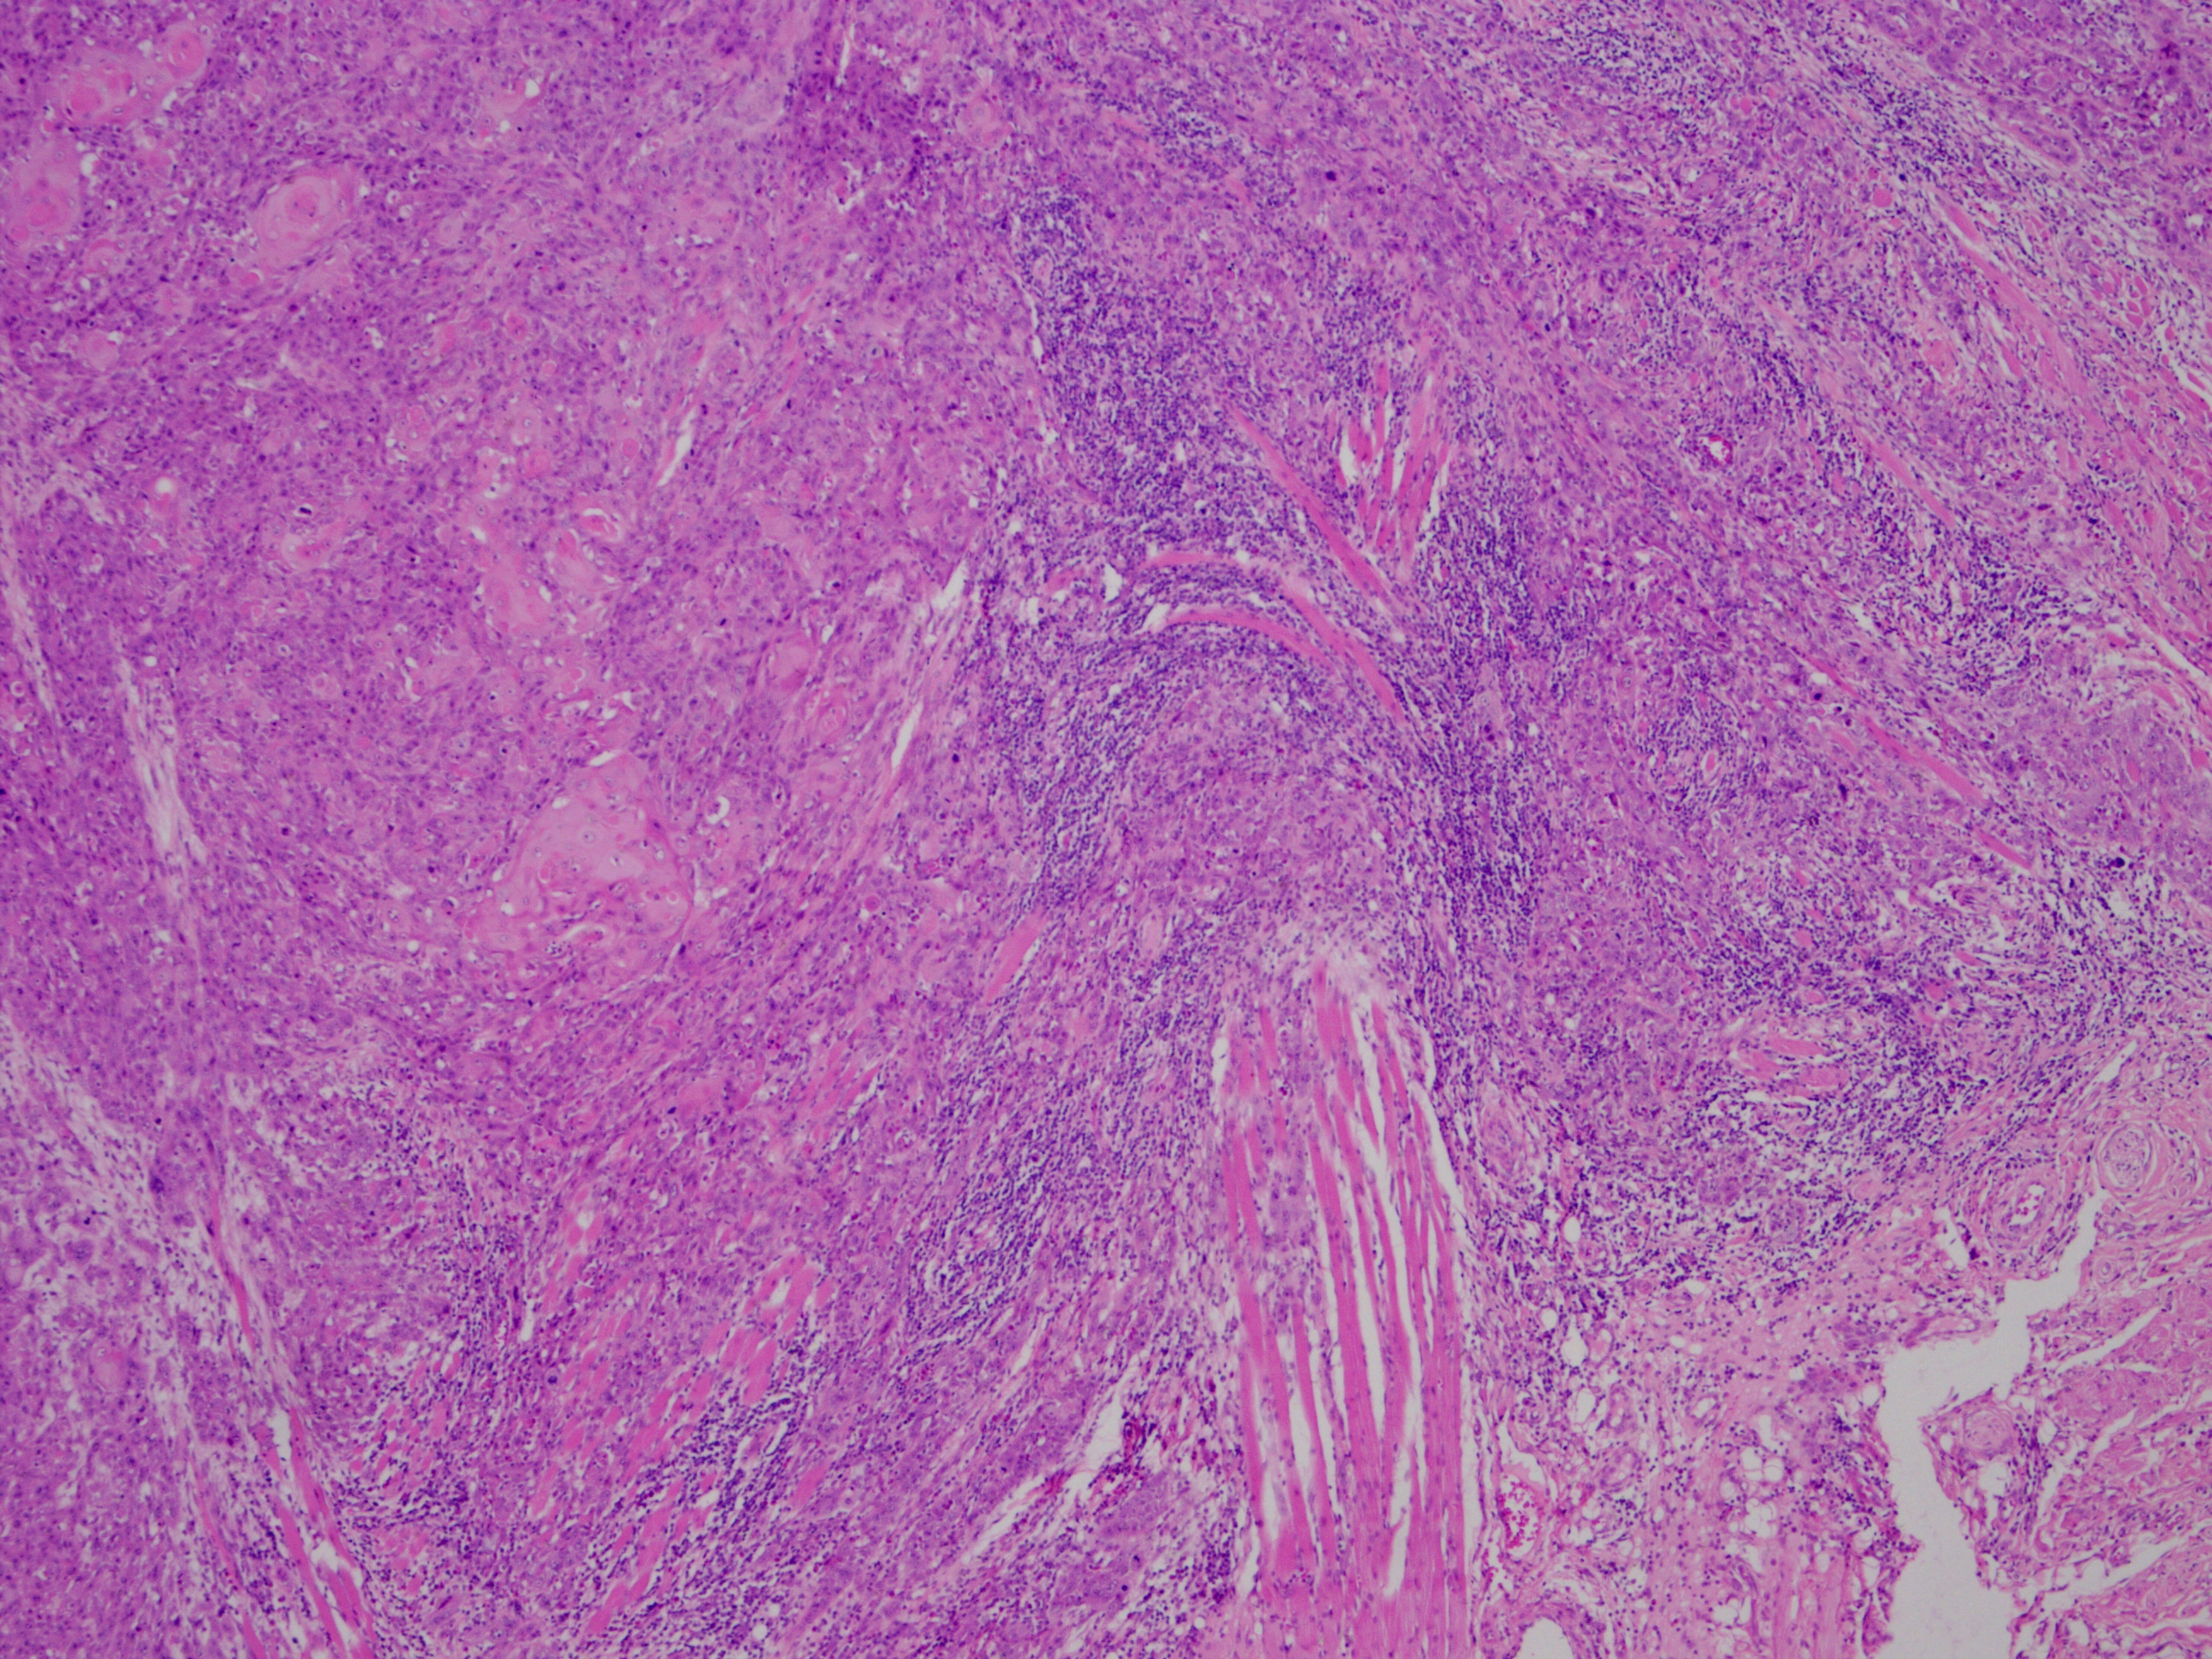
View 1: 4× objective.
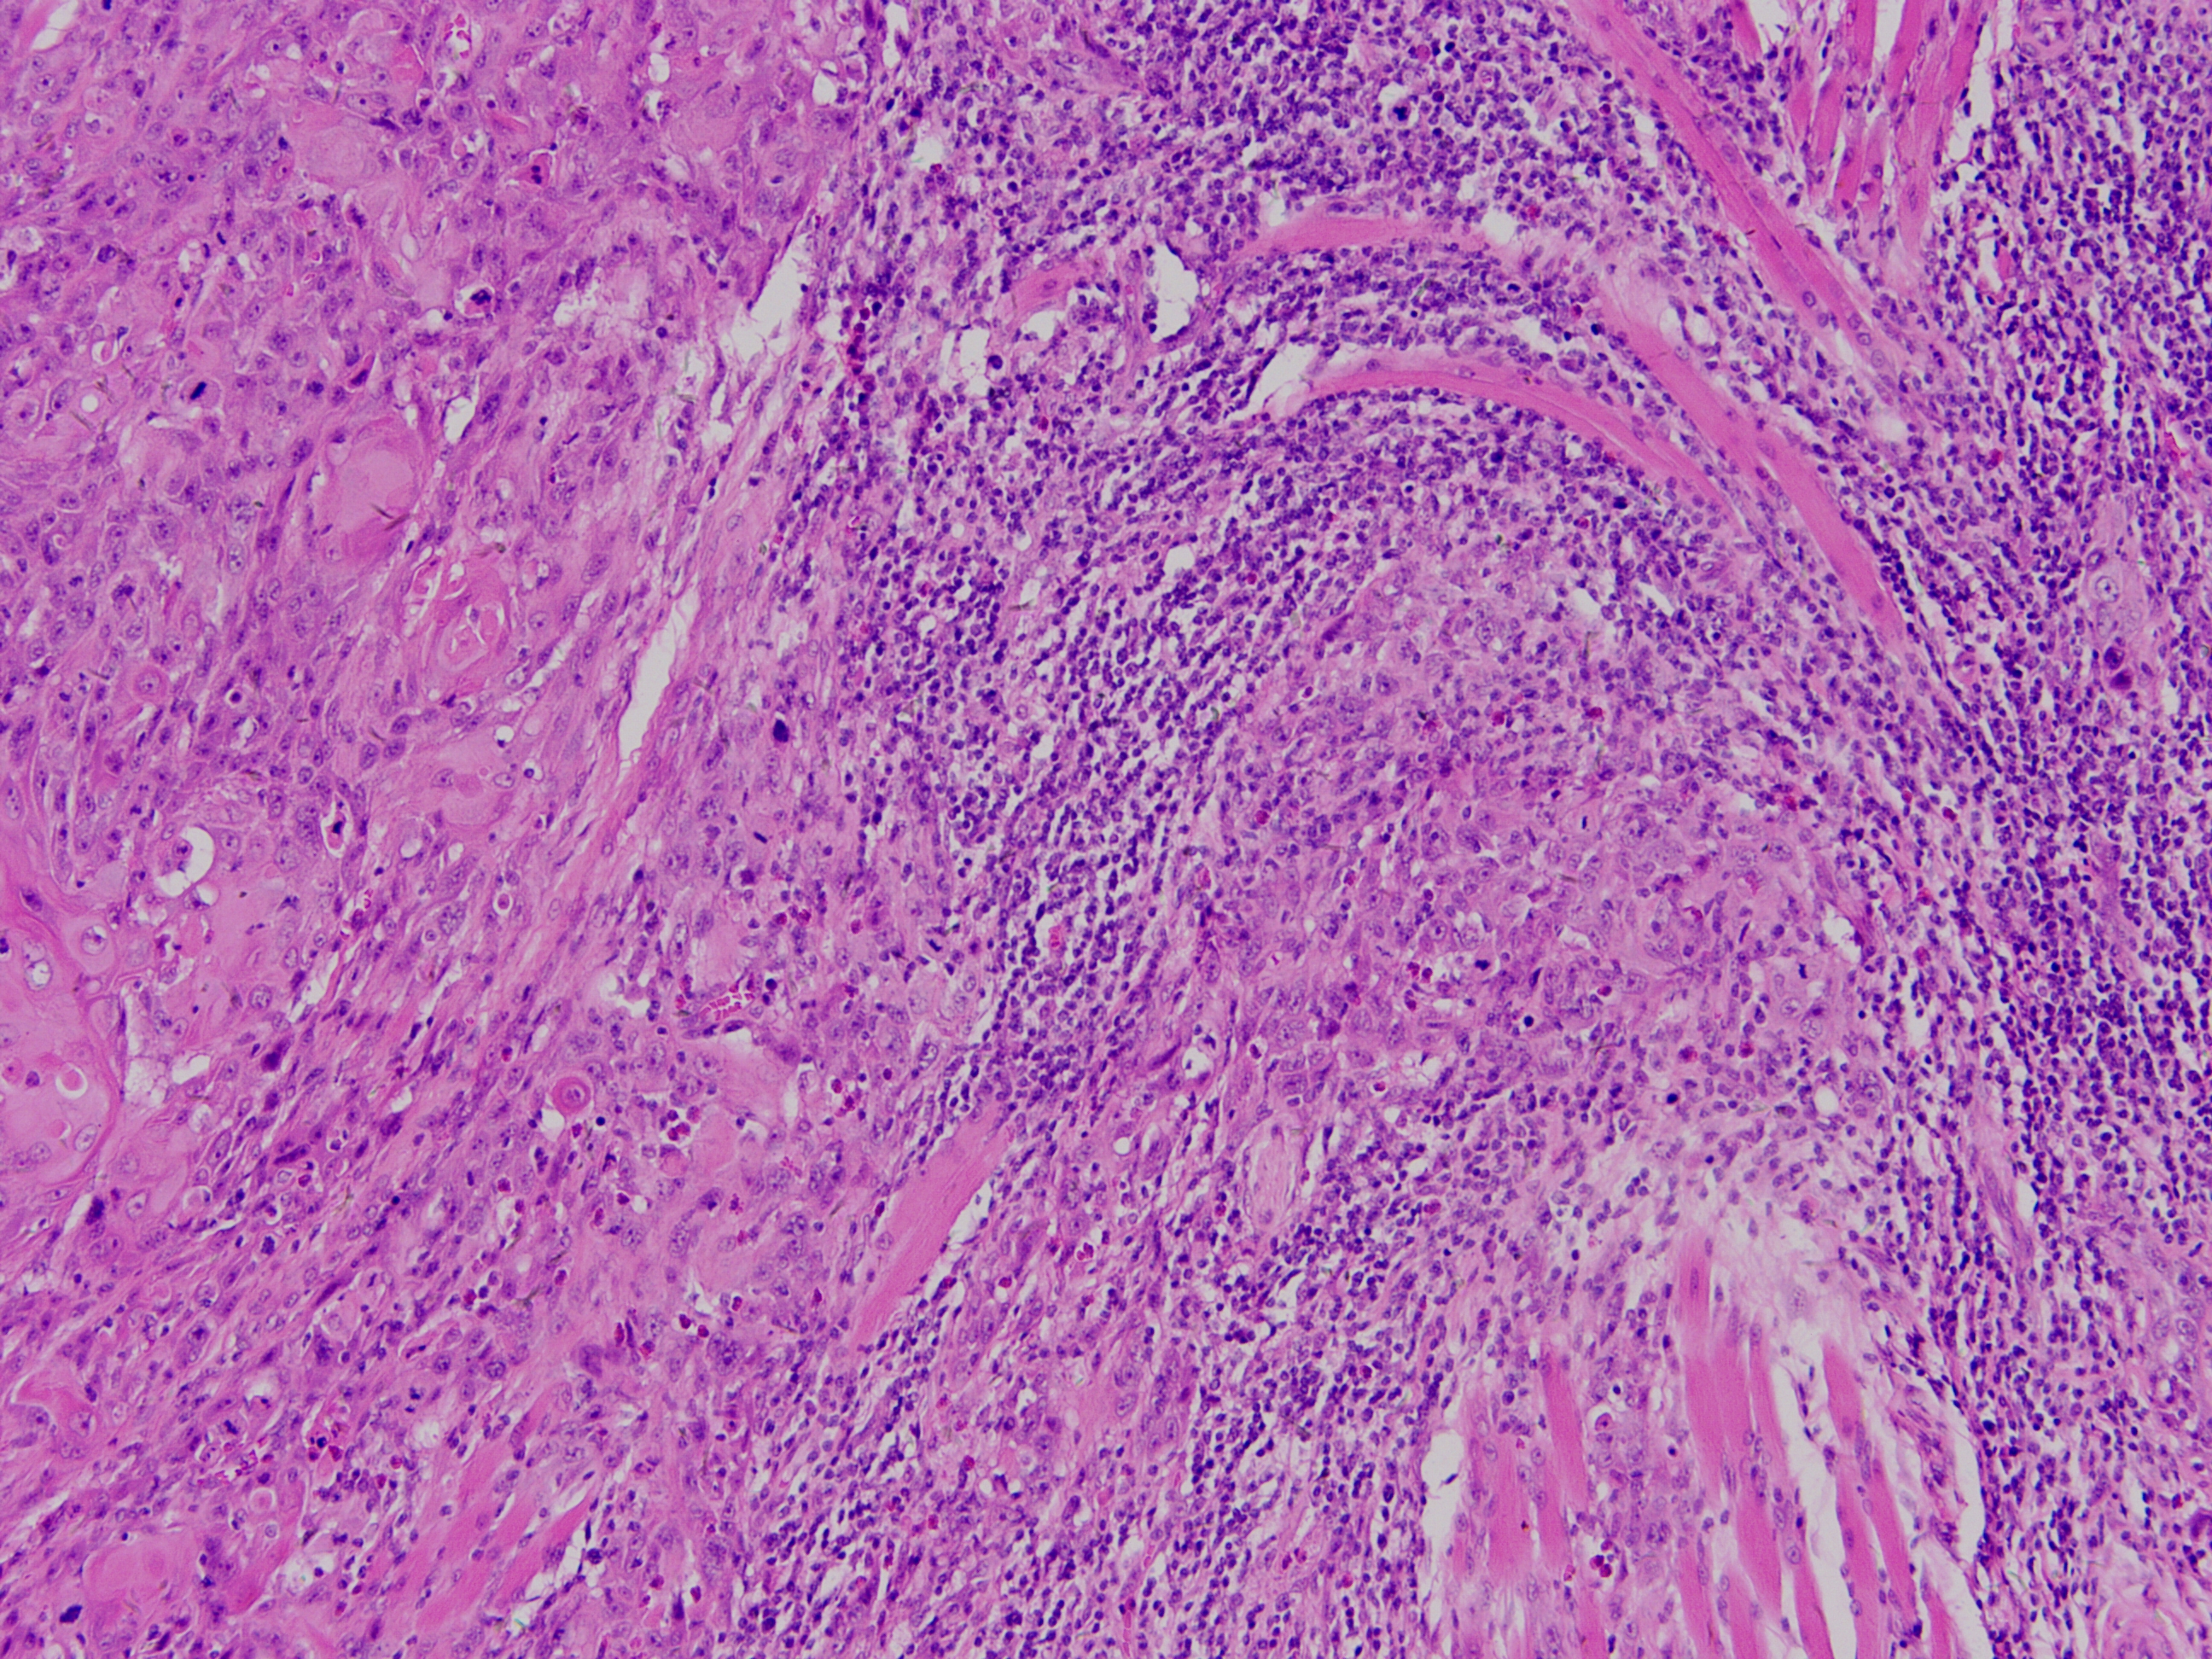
View 2: 10× objective.
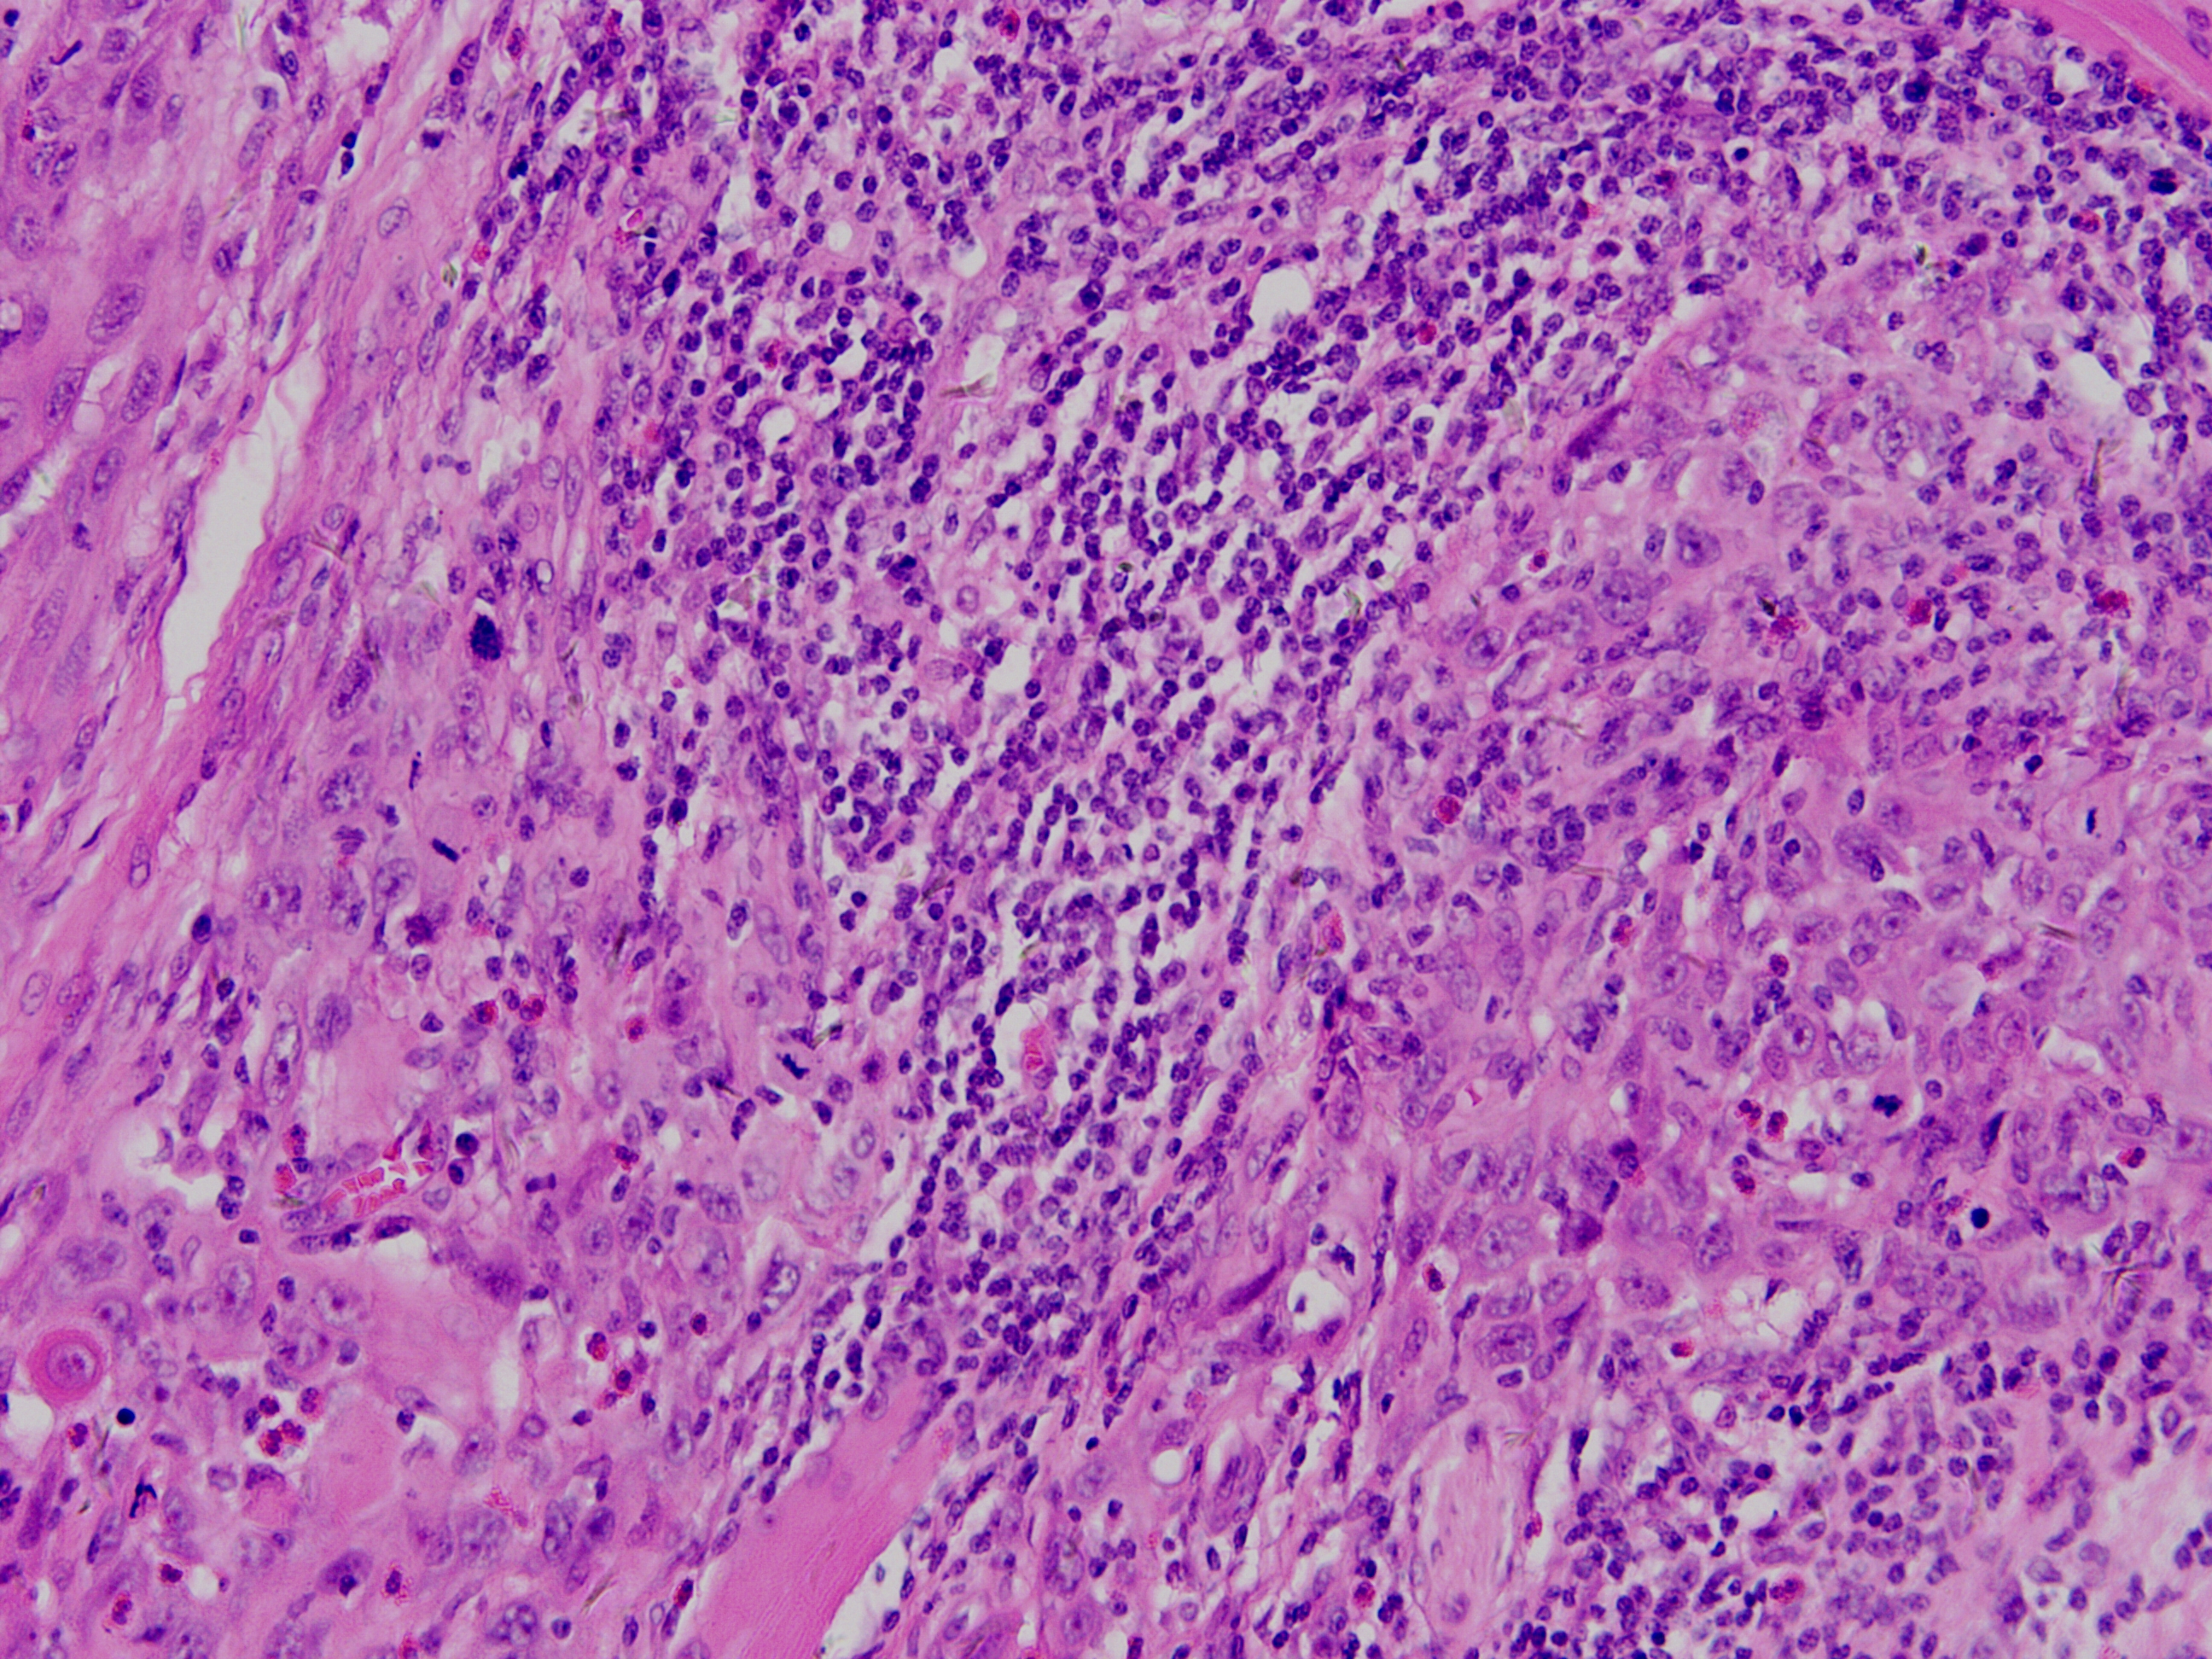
View 3: 20× objective.
Paraffin section from the tongue, H&E: three views of one area from the tumor core.
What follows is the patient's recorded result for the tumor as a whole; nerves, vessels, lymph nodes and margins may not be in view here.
The diagnosis is moderately differentiated oral squamous cell carcinoma. The record does not list perineural invasion (PNI), vascular invasion or metastasis to head and neck lymph nodes. The resection margin was clear of tumor.